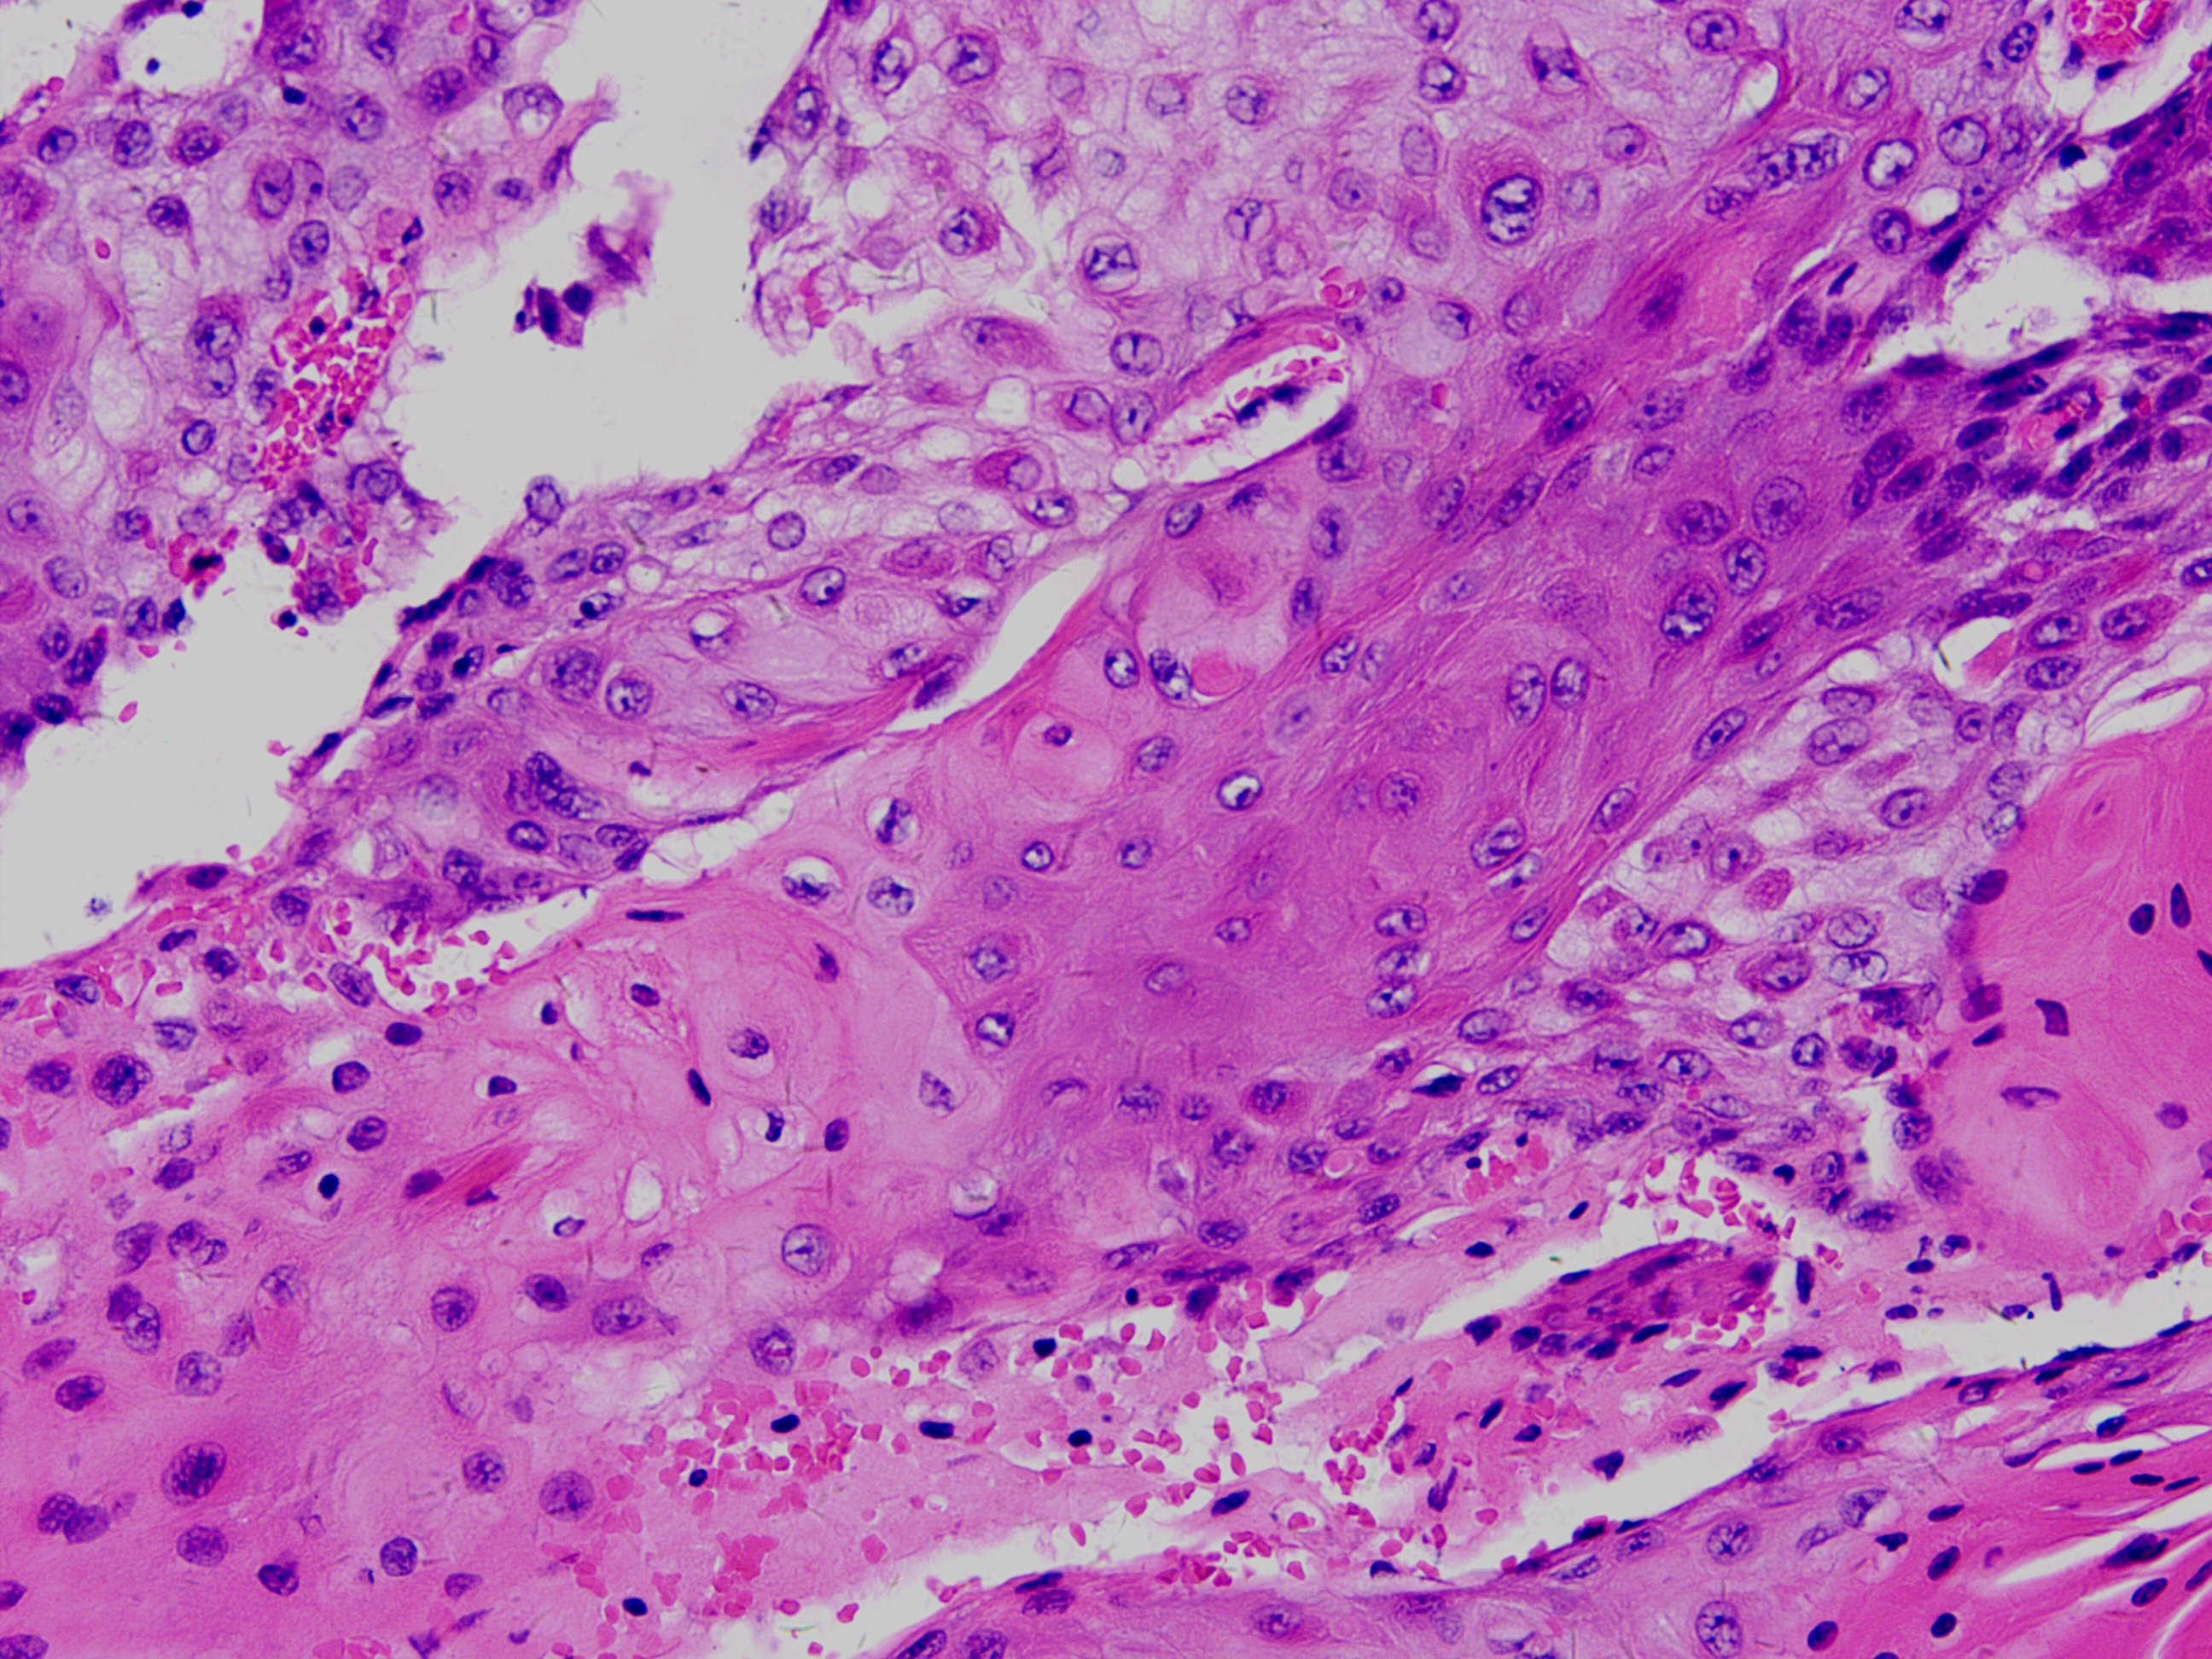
View 1: 20x objective.
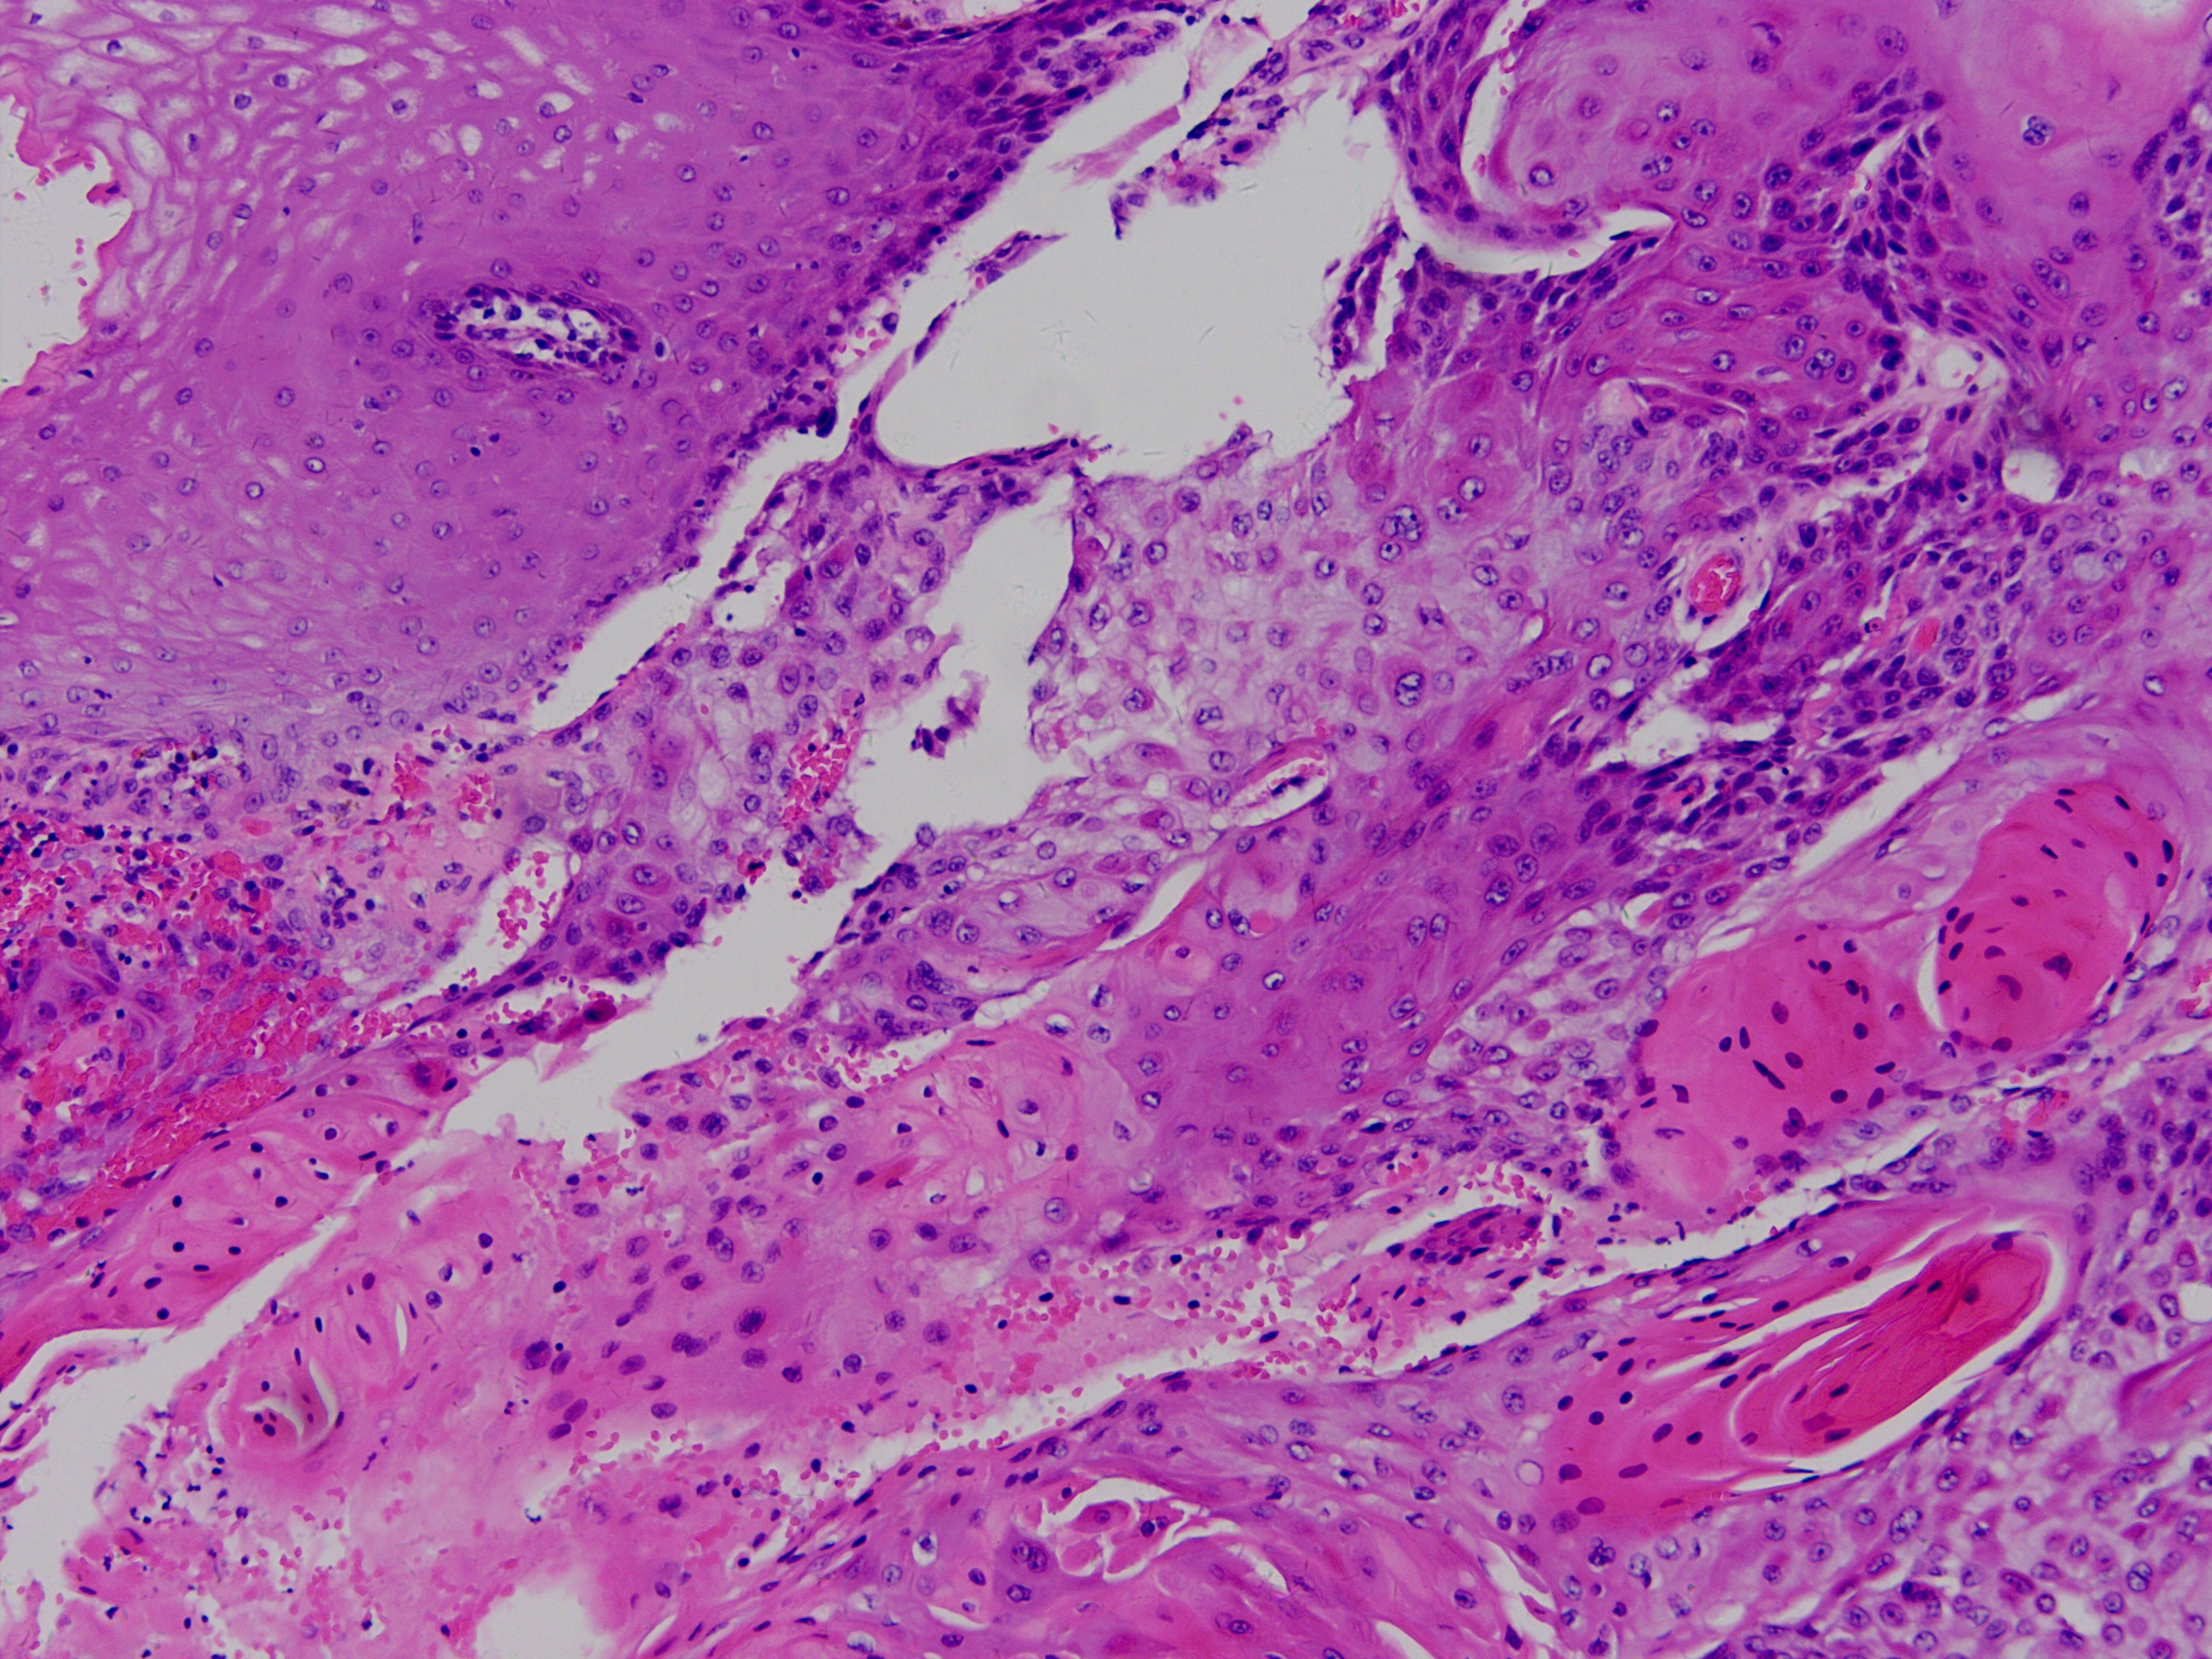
View 2: 10x objective.
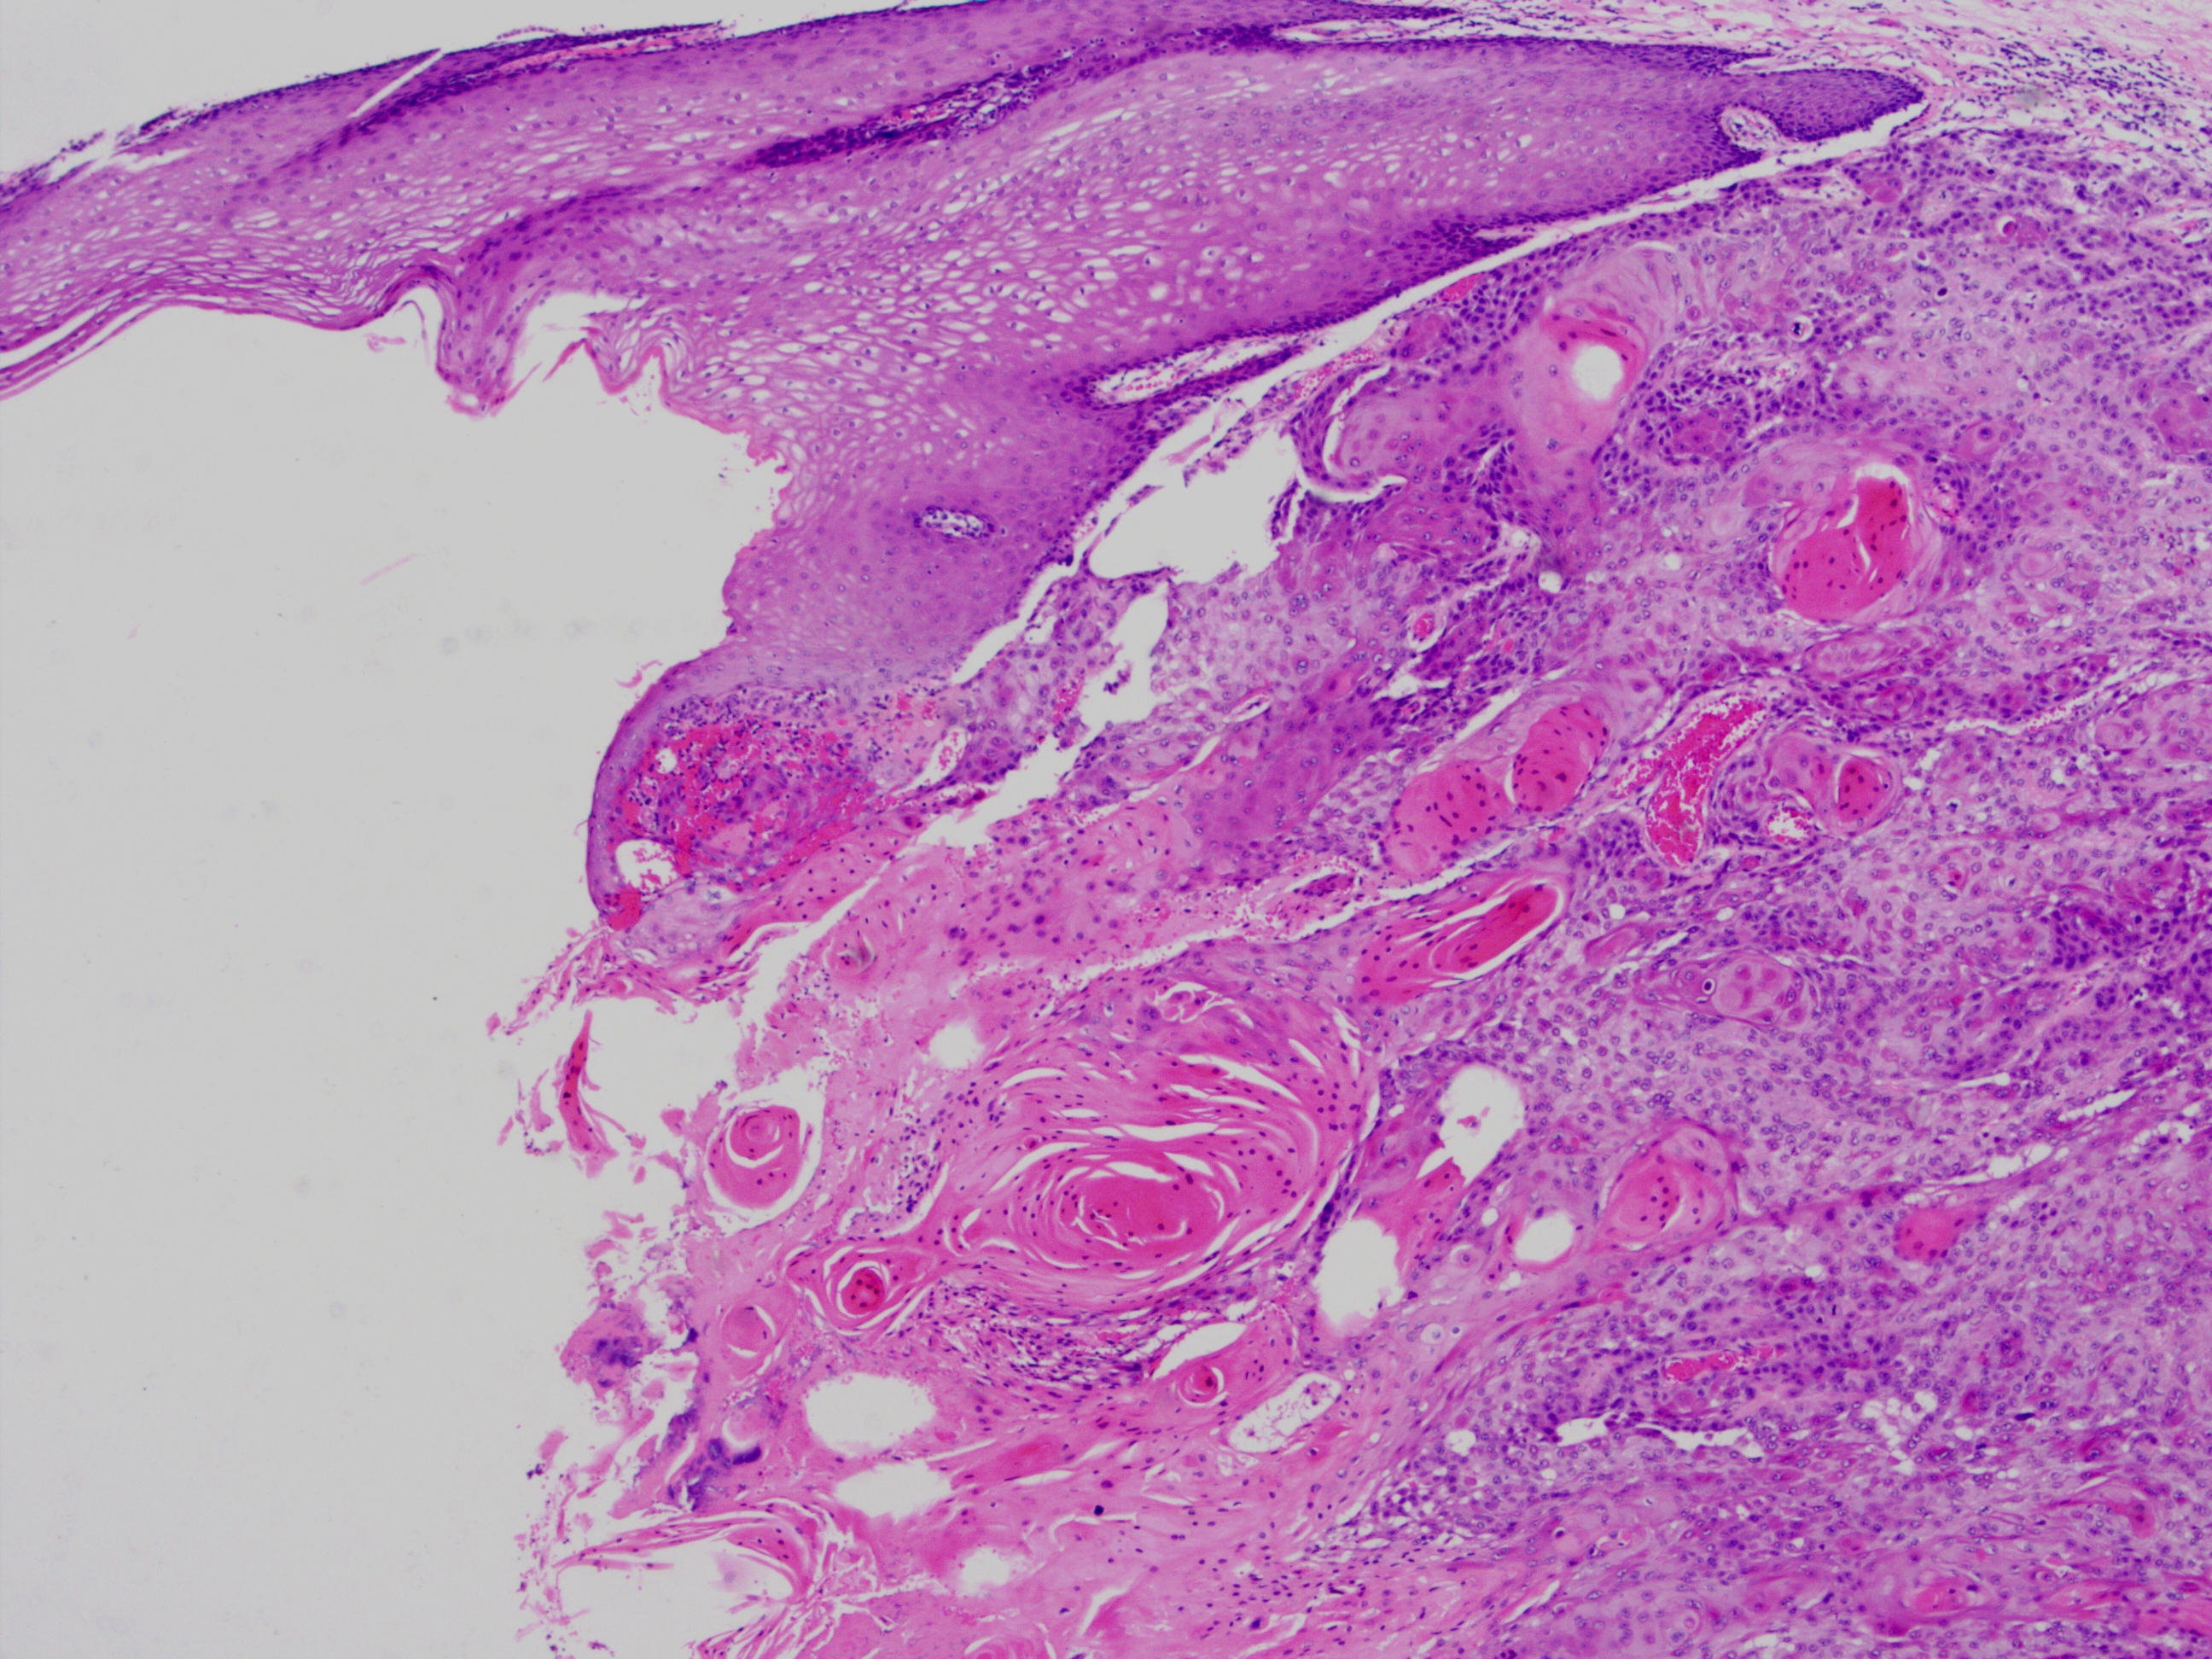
View 3: 4x objective.
Light microscopy, hematoxylin and eosin stain, tissue from the buccal mucosa. In view is the tumor.
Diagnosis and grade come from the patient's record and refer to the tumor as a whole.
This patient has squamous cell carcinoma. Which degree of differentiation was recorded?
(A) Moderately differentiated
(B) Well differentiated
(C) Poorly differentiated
Well differentiated (option B).